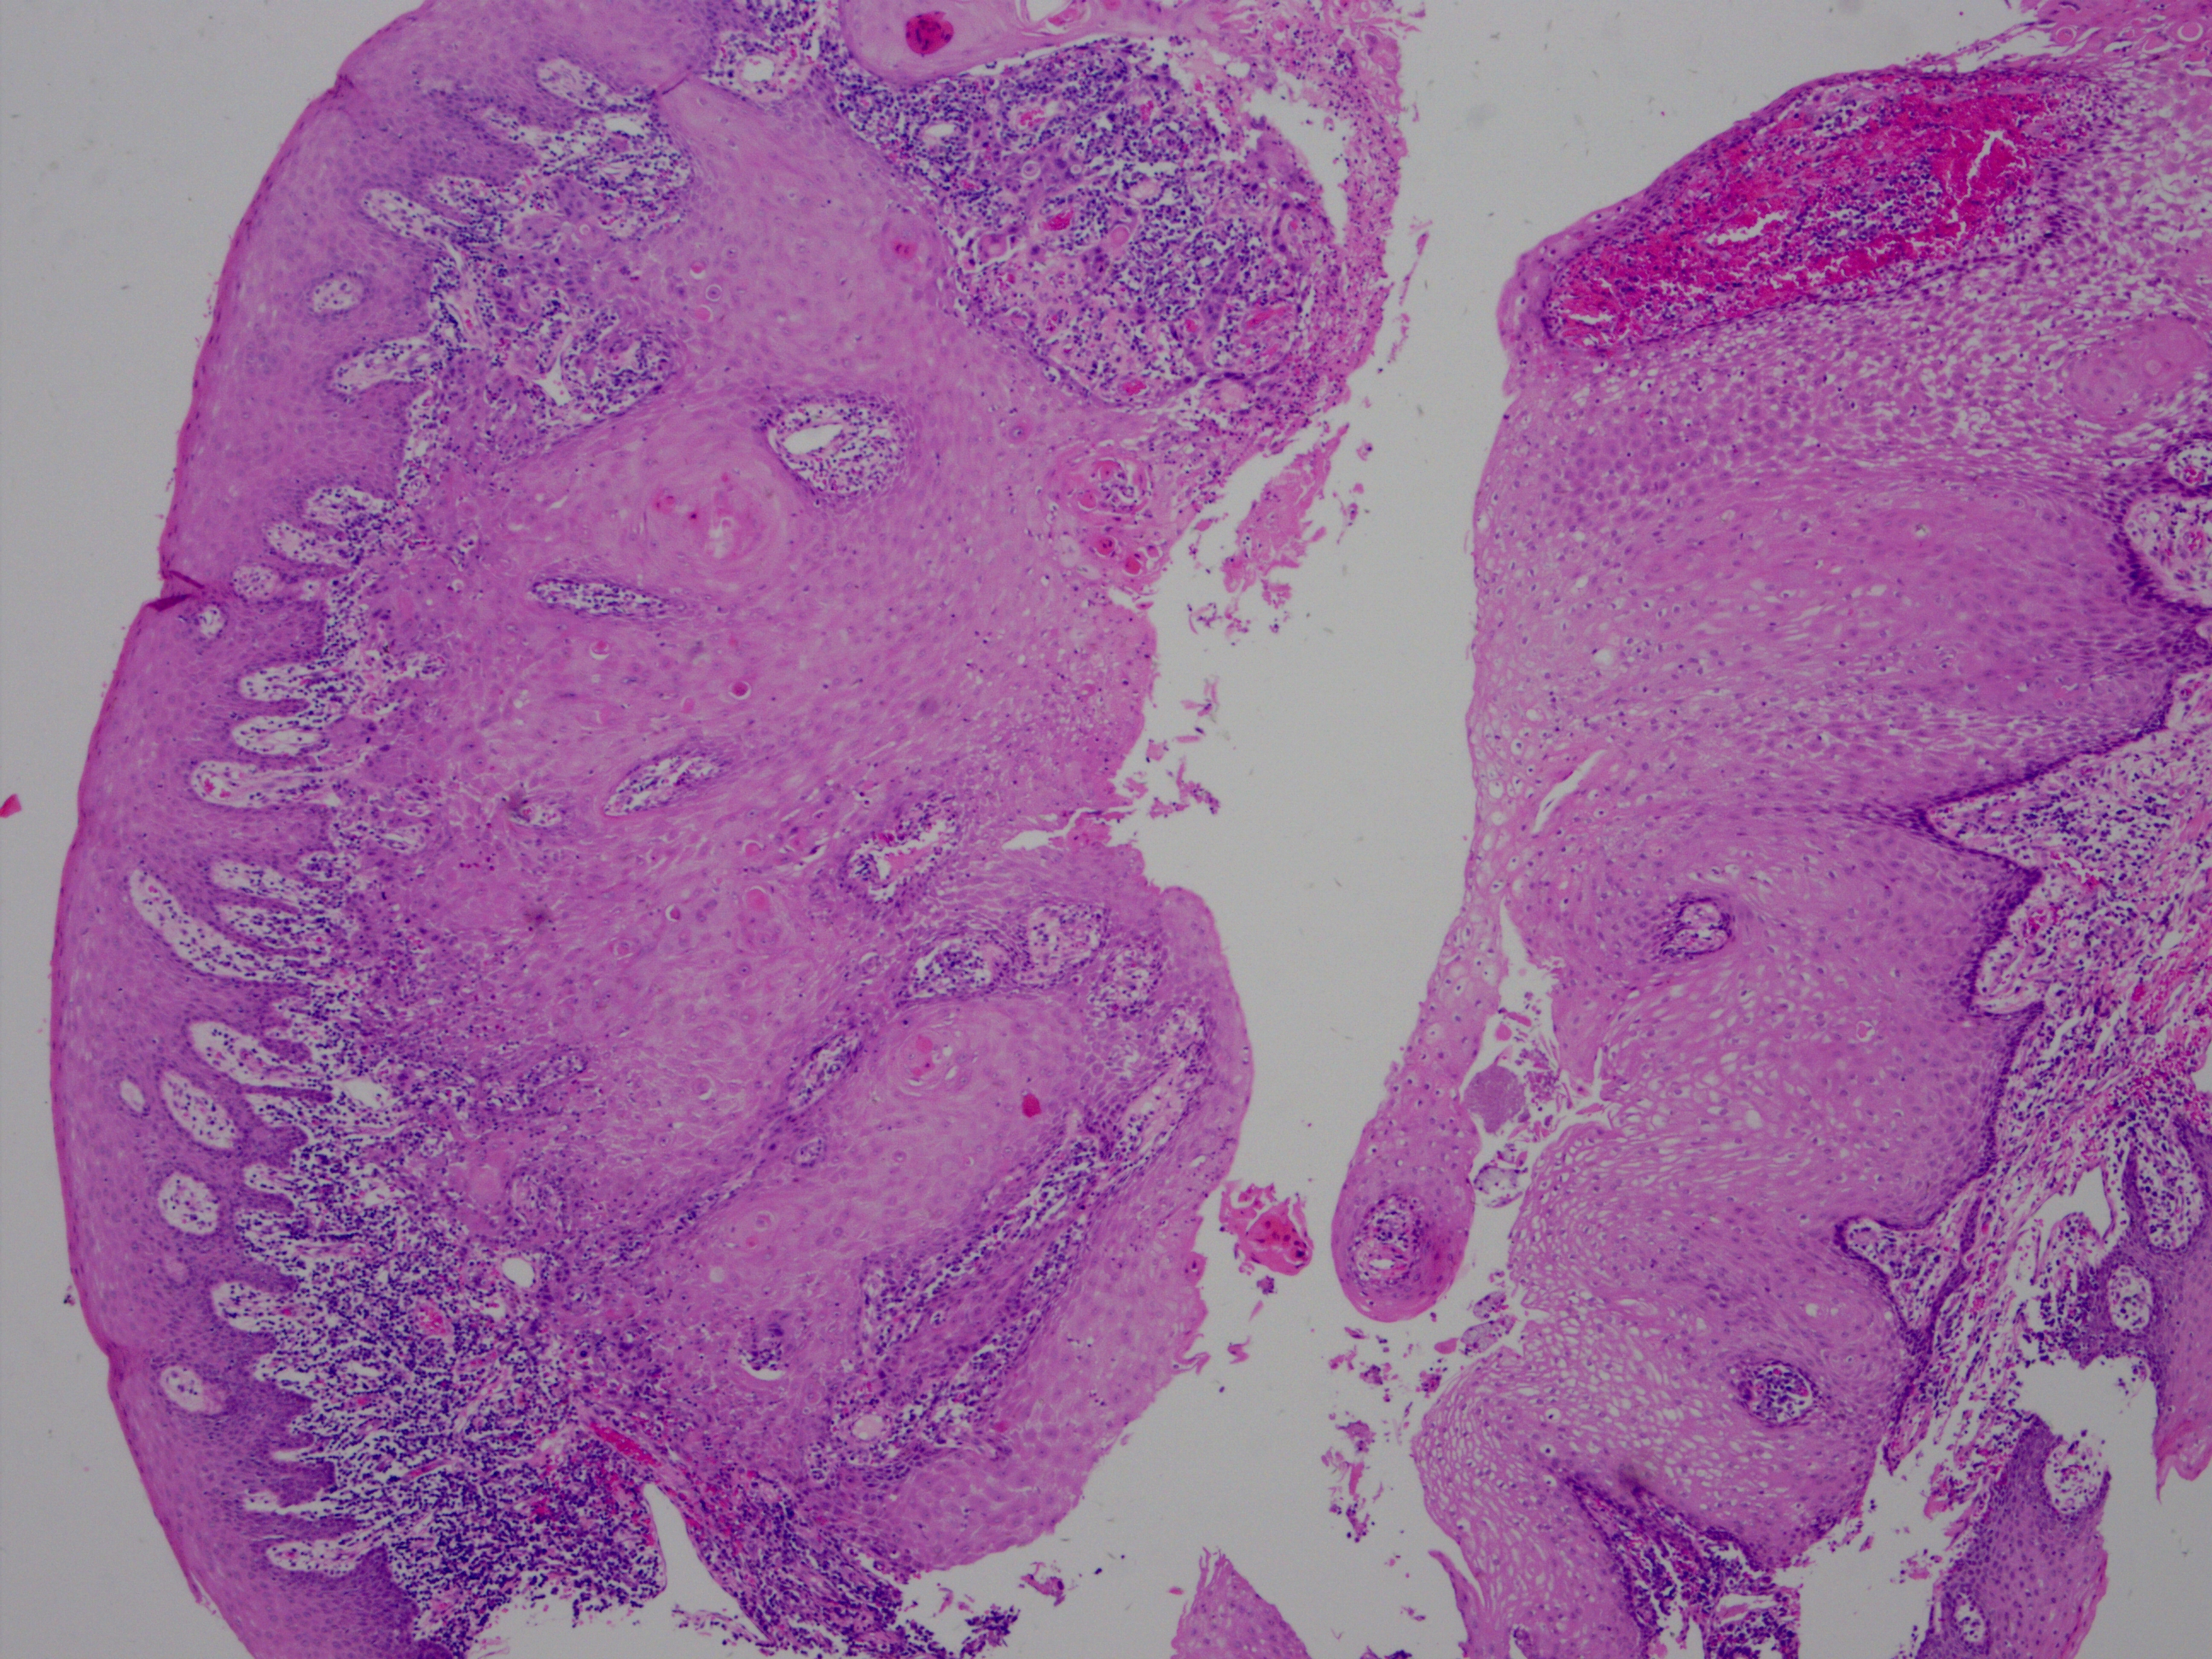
View 1: 4x objective.
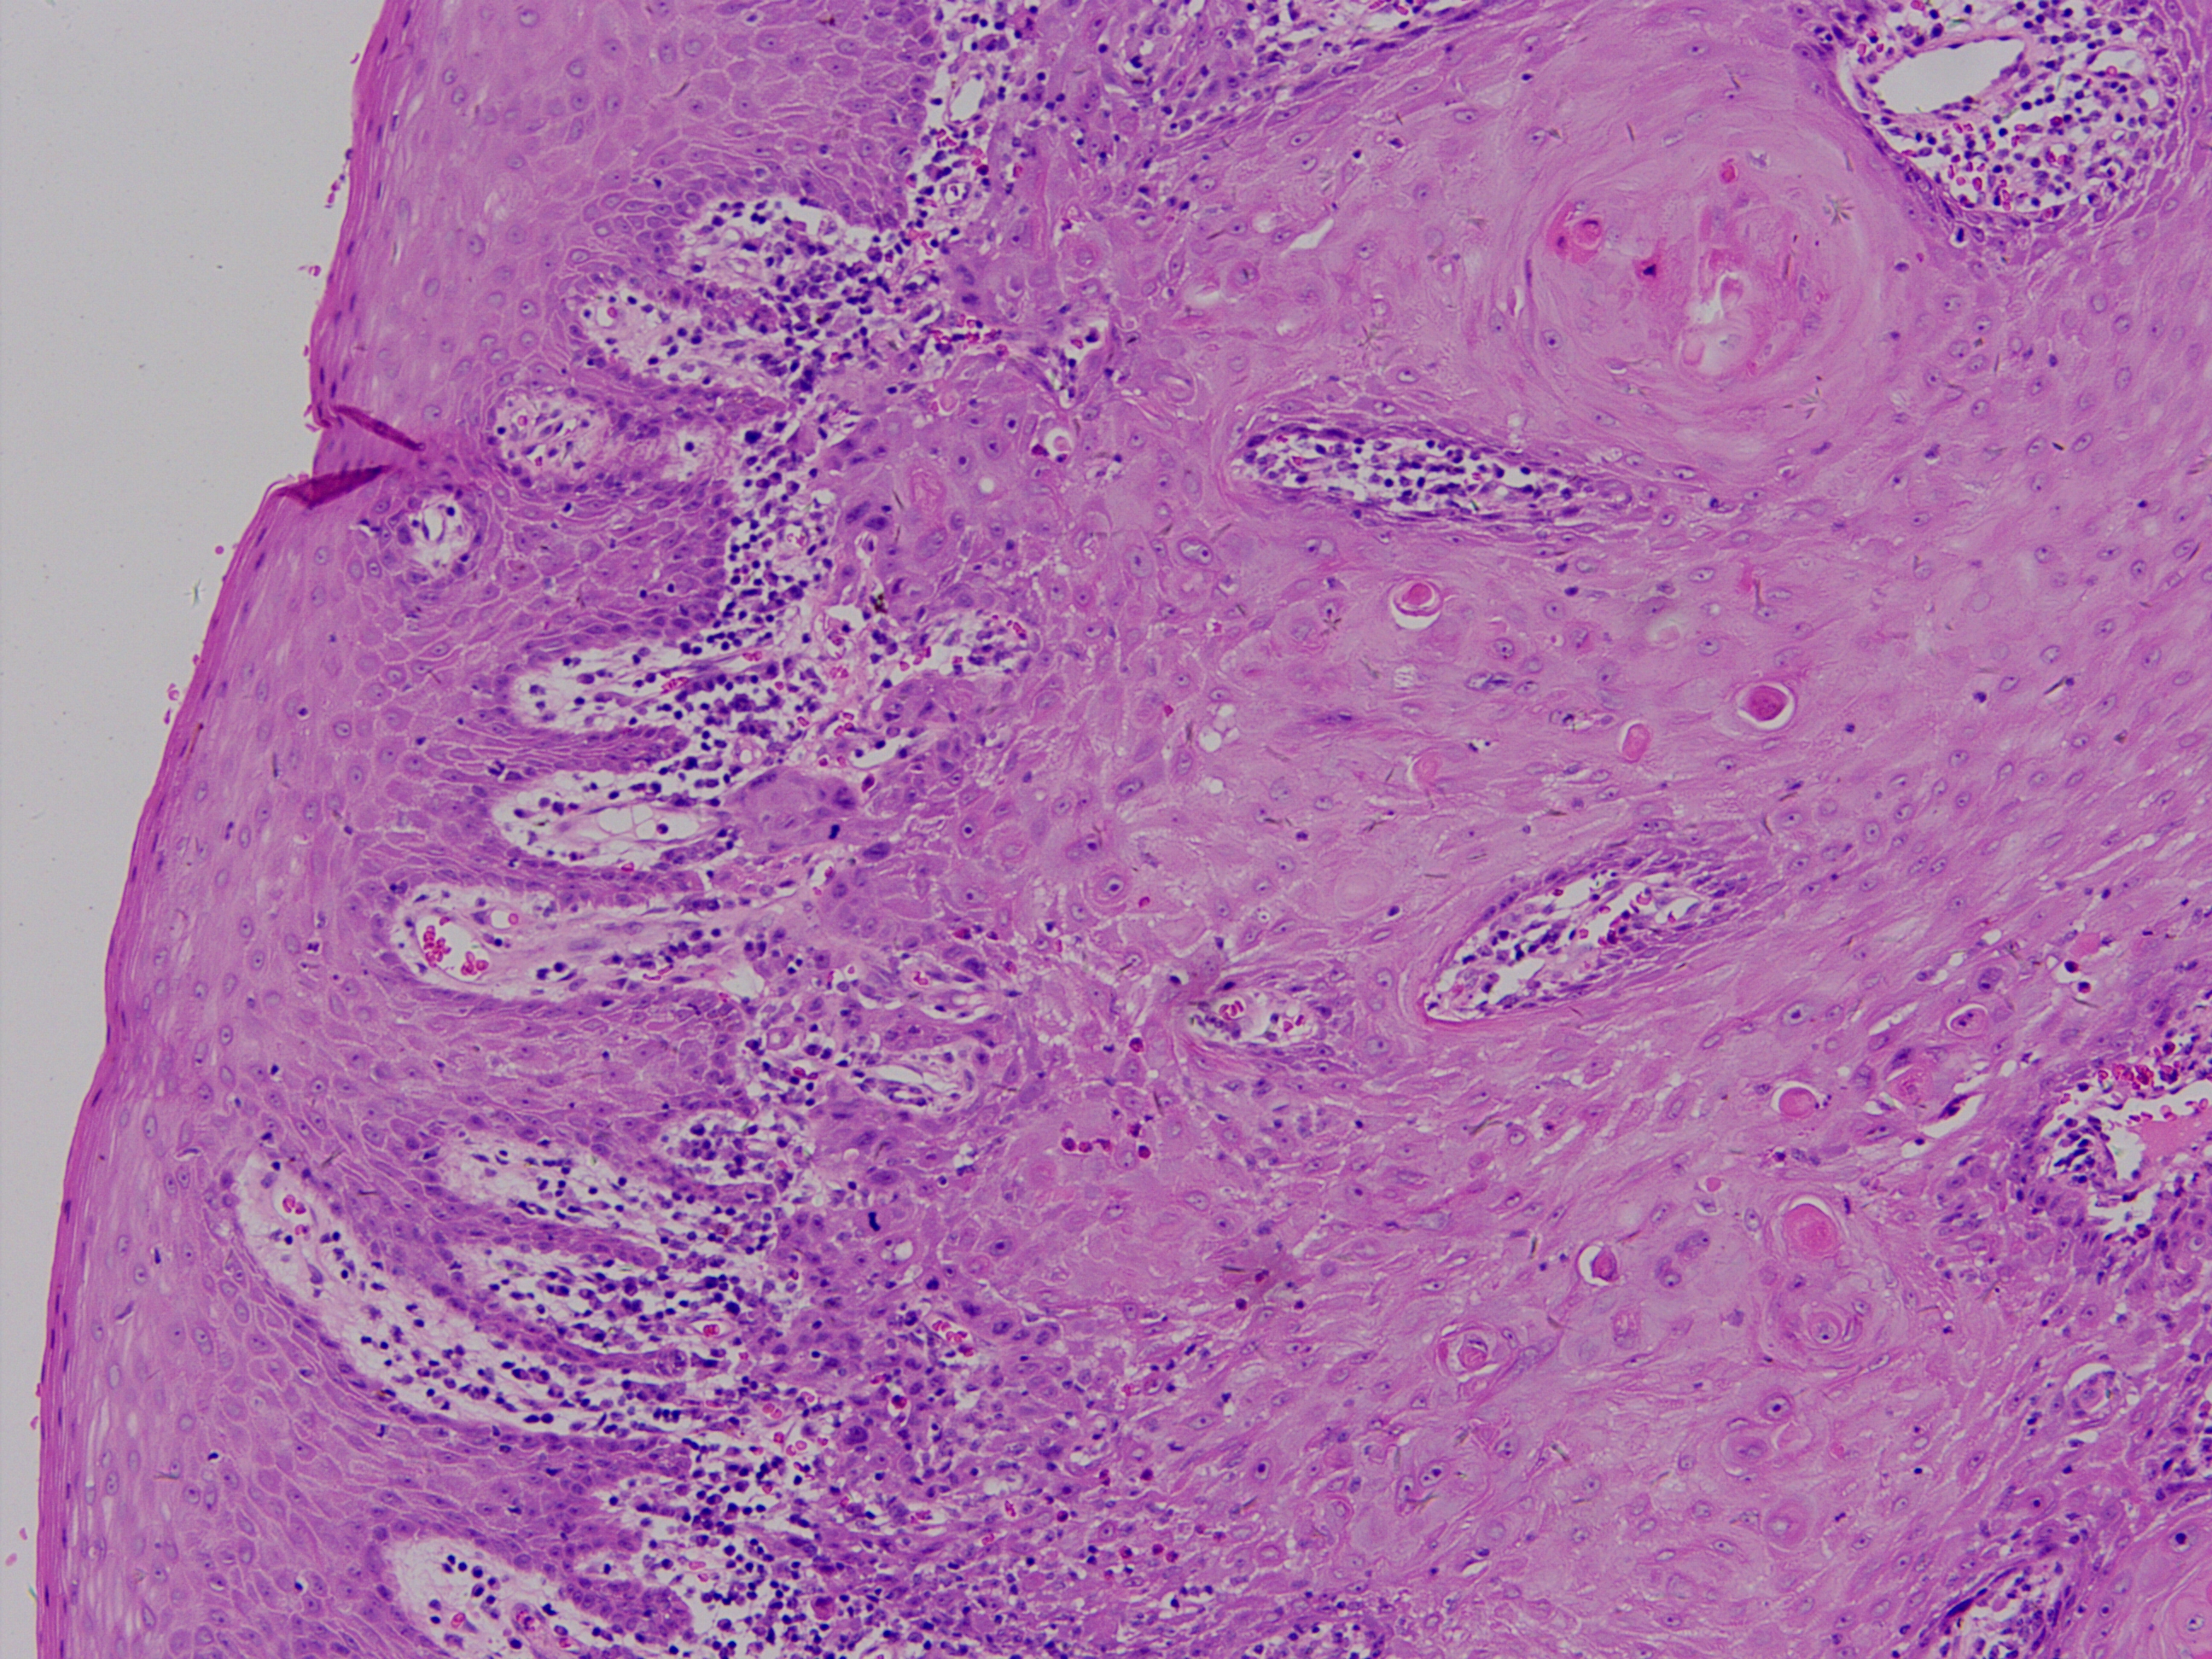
View 2: 10x objective.
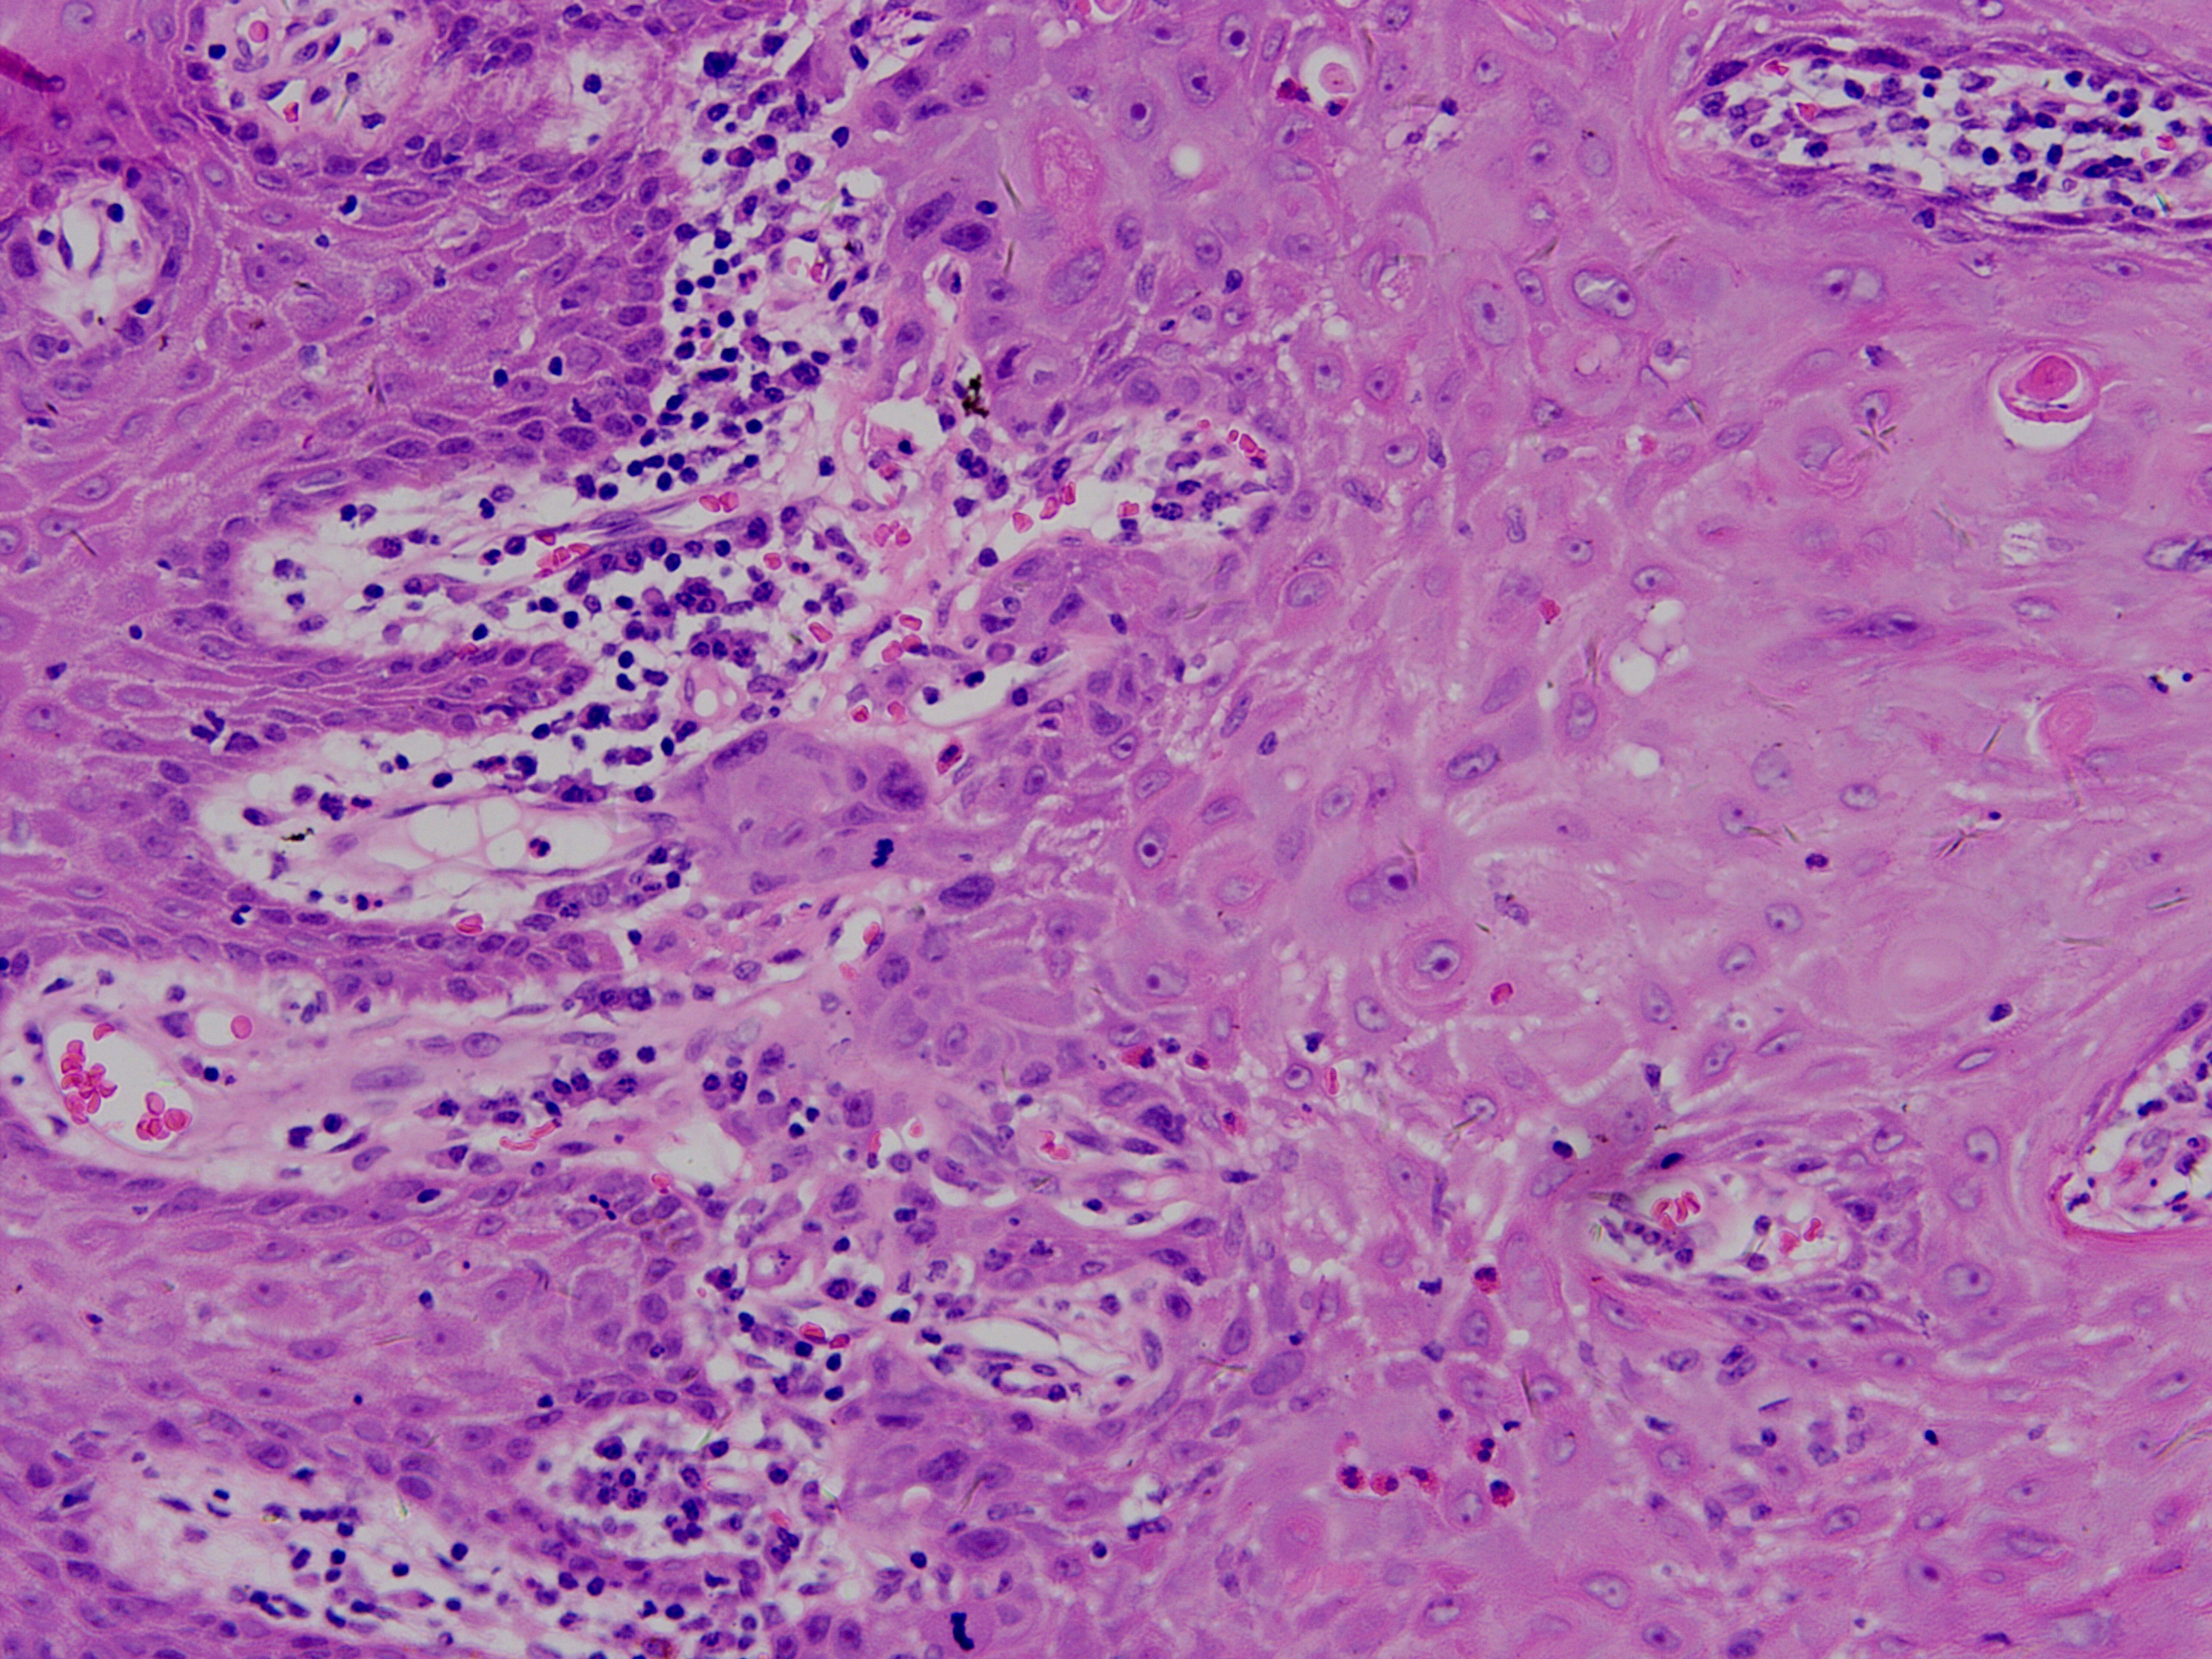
View 3: 20x objective.
Formalin-fixed, paraffin-embedded tissue from the gingiva or jaw, stained with H&E; three views of one area from the tumor.
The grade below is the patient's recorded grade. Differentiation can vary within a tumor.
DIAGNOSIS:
Squamous cell carcinoma (SCC), moderately differentiated.